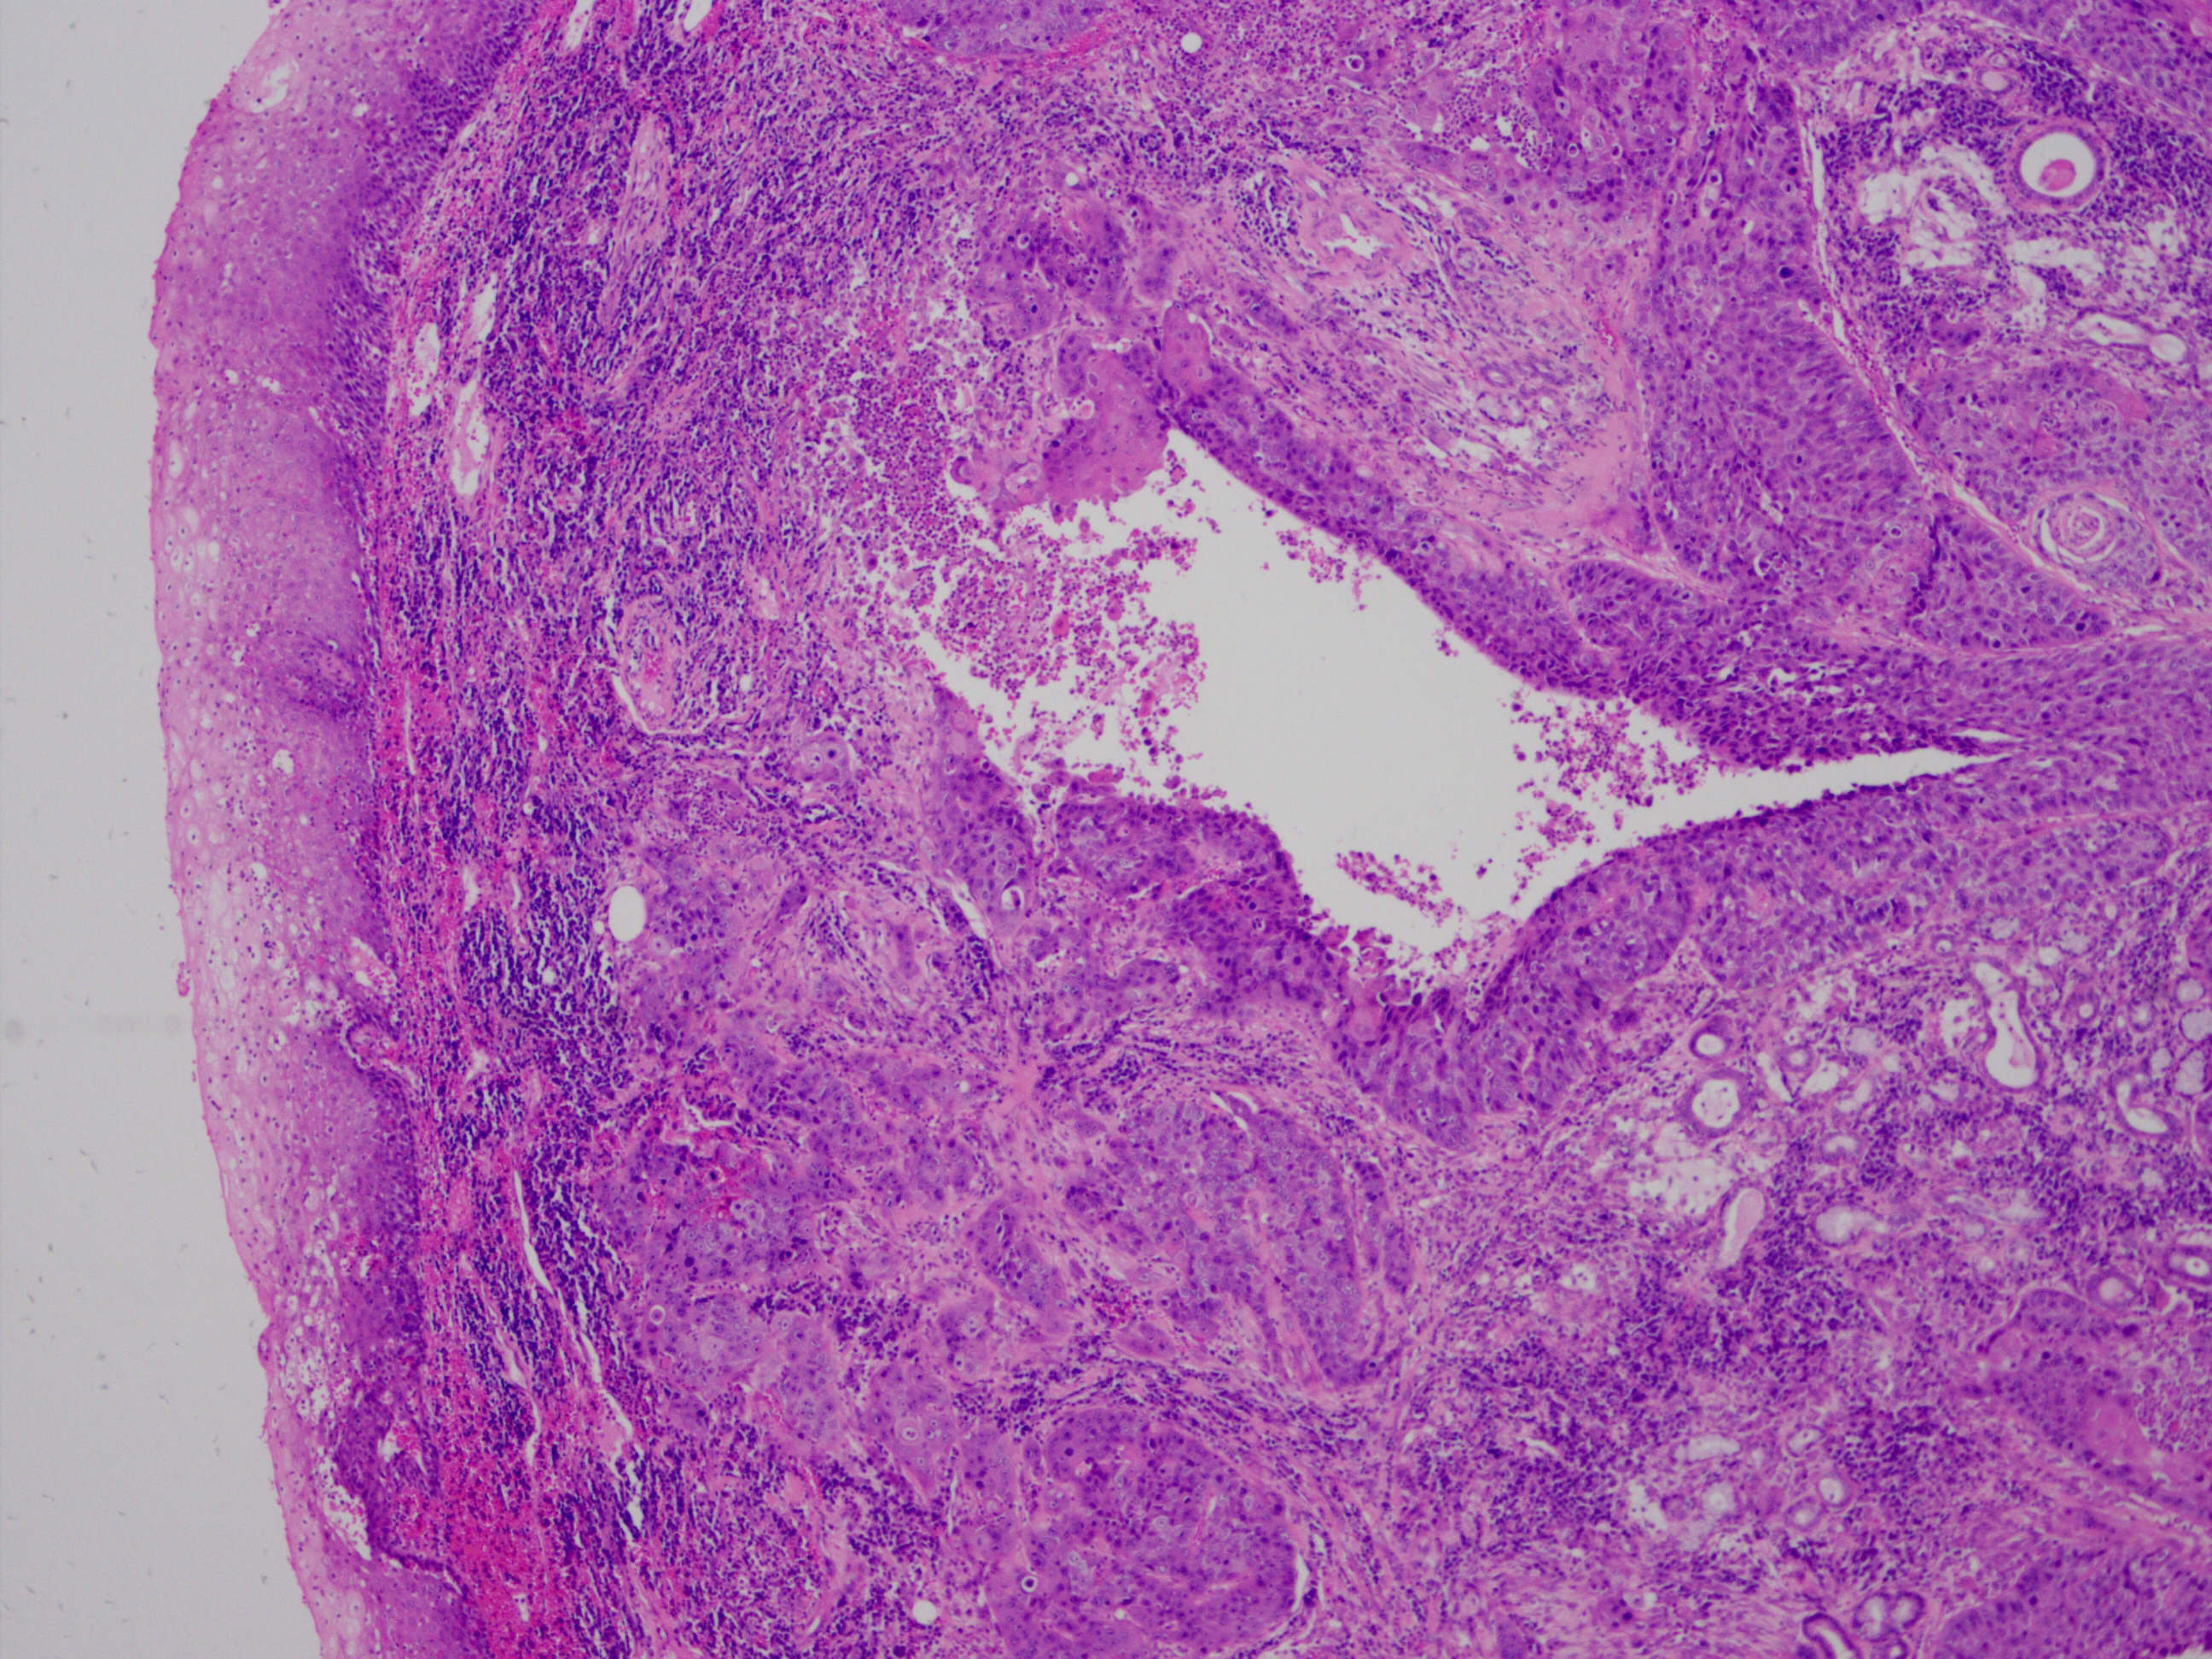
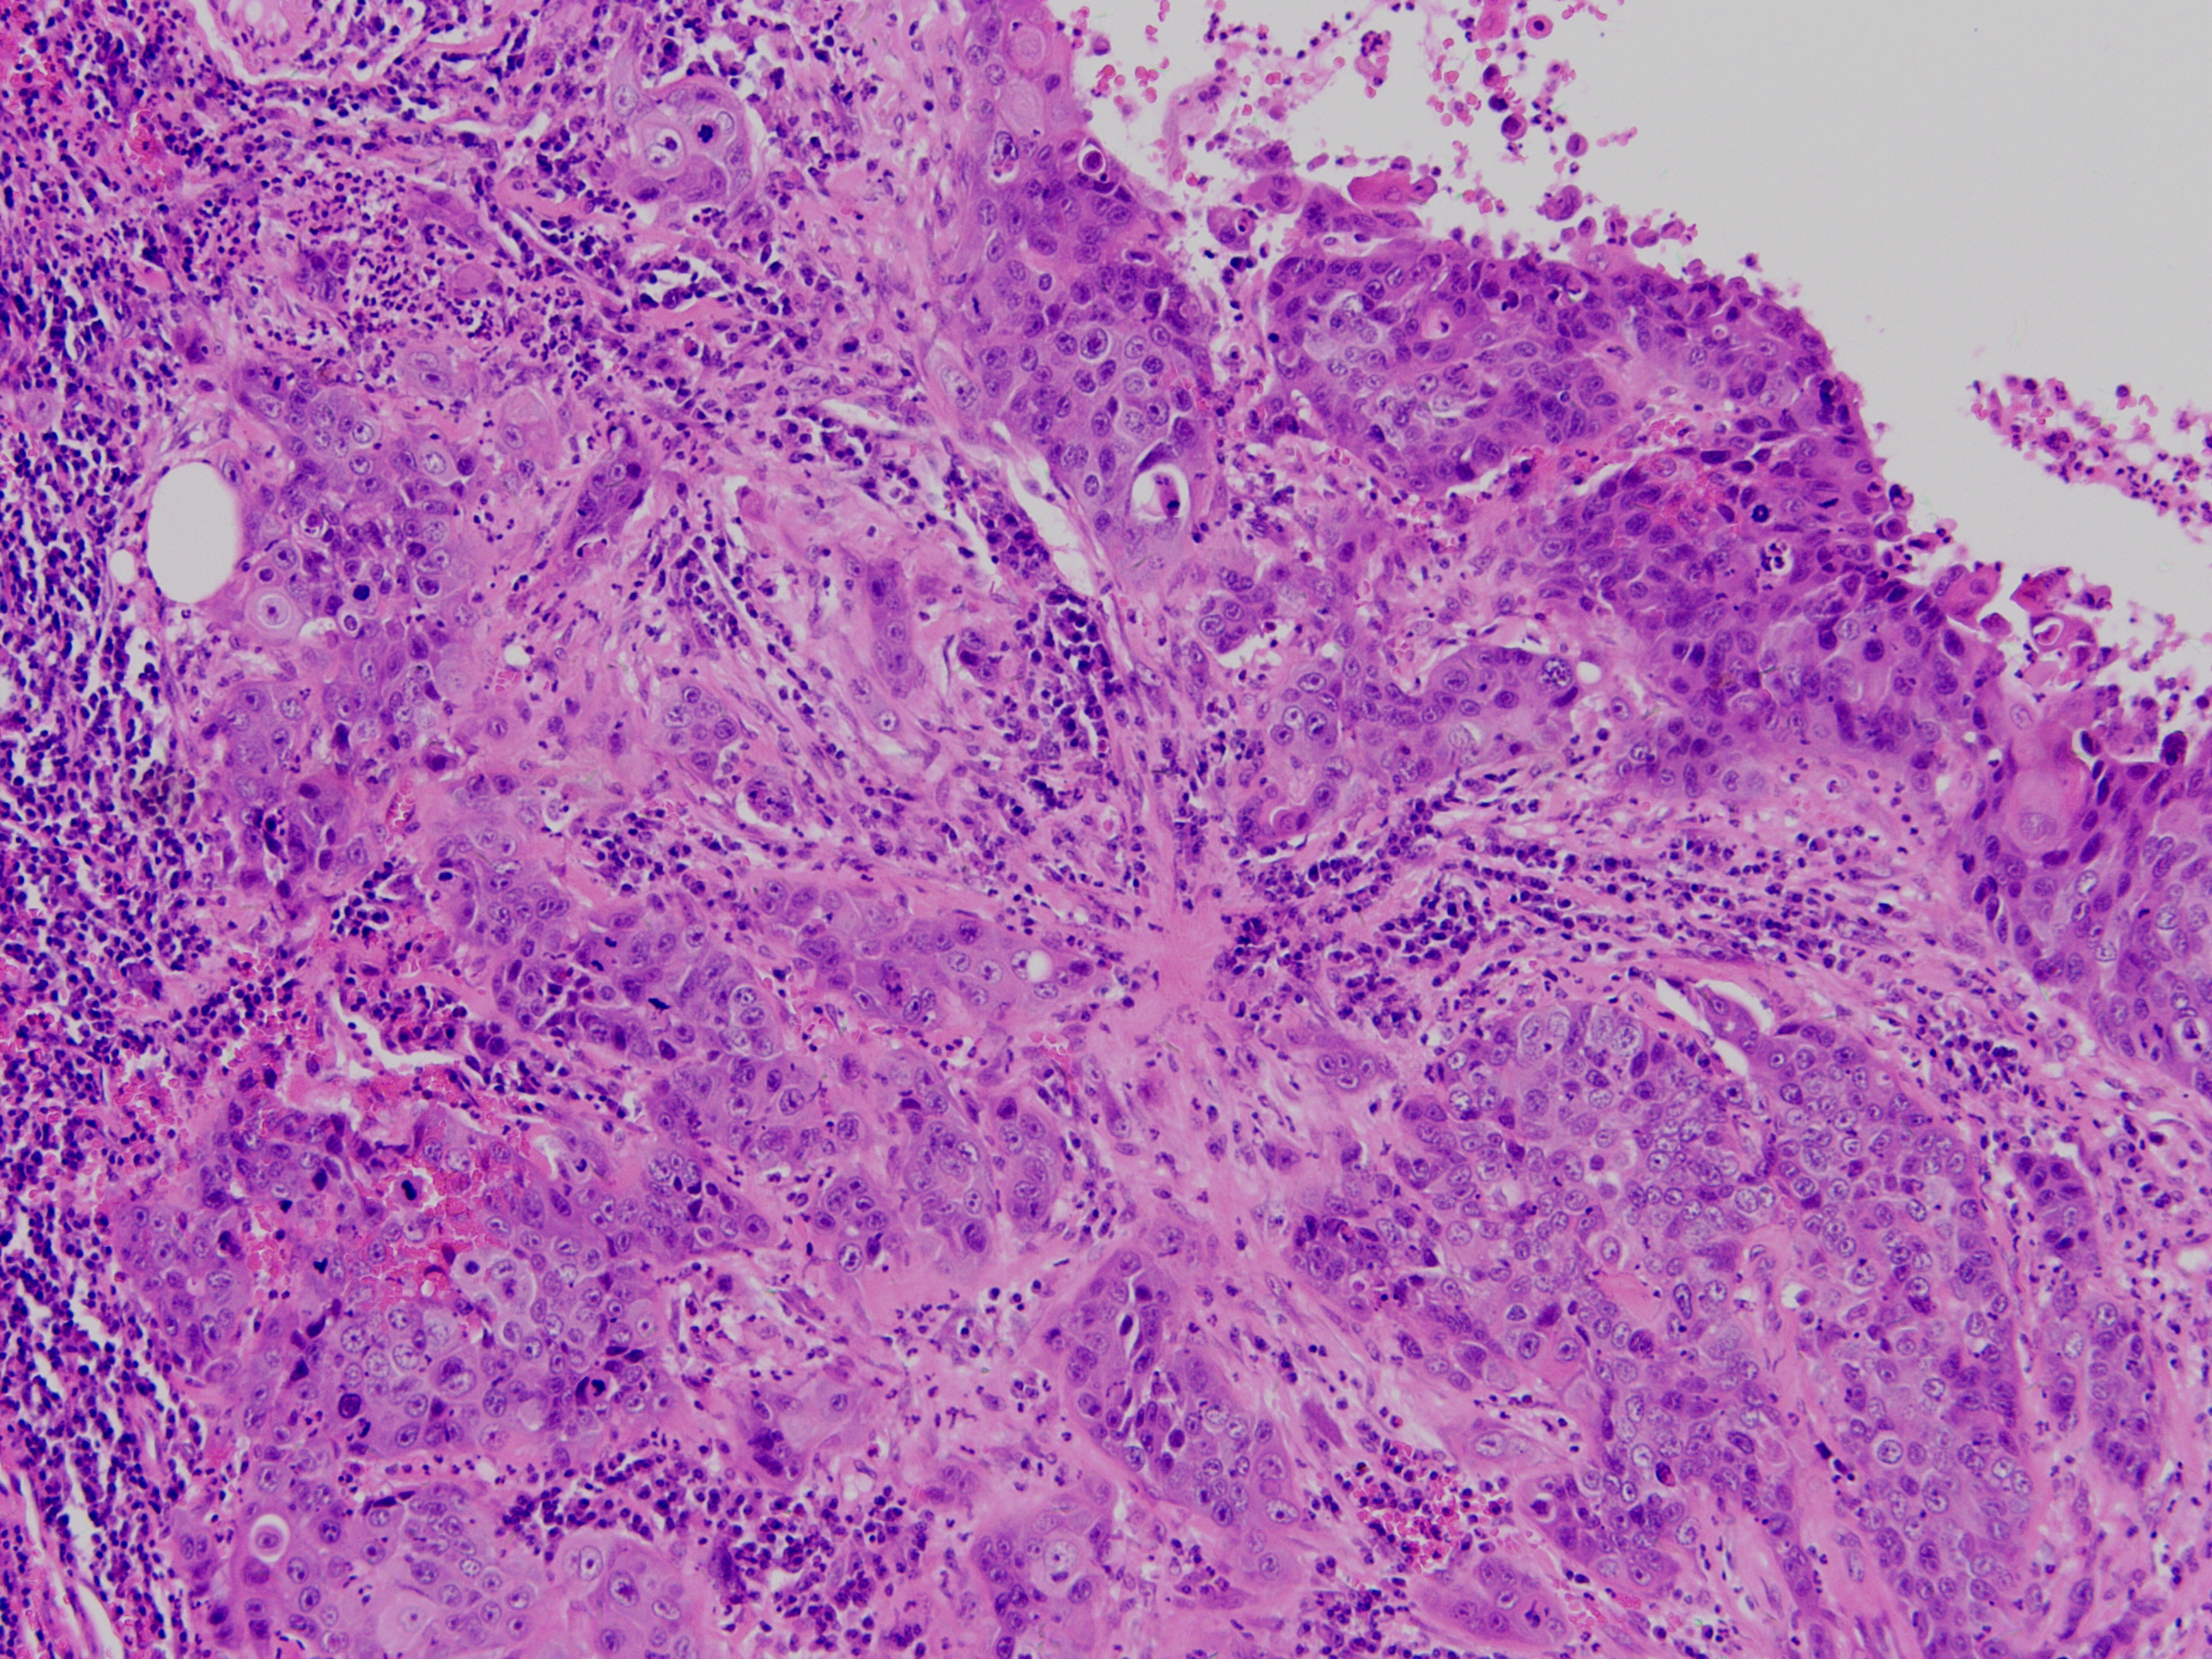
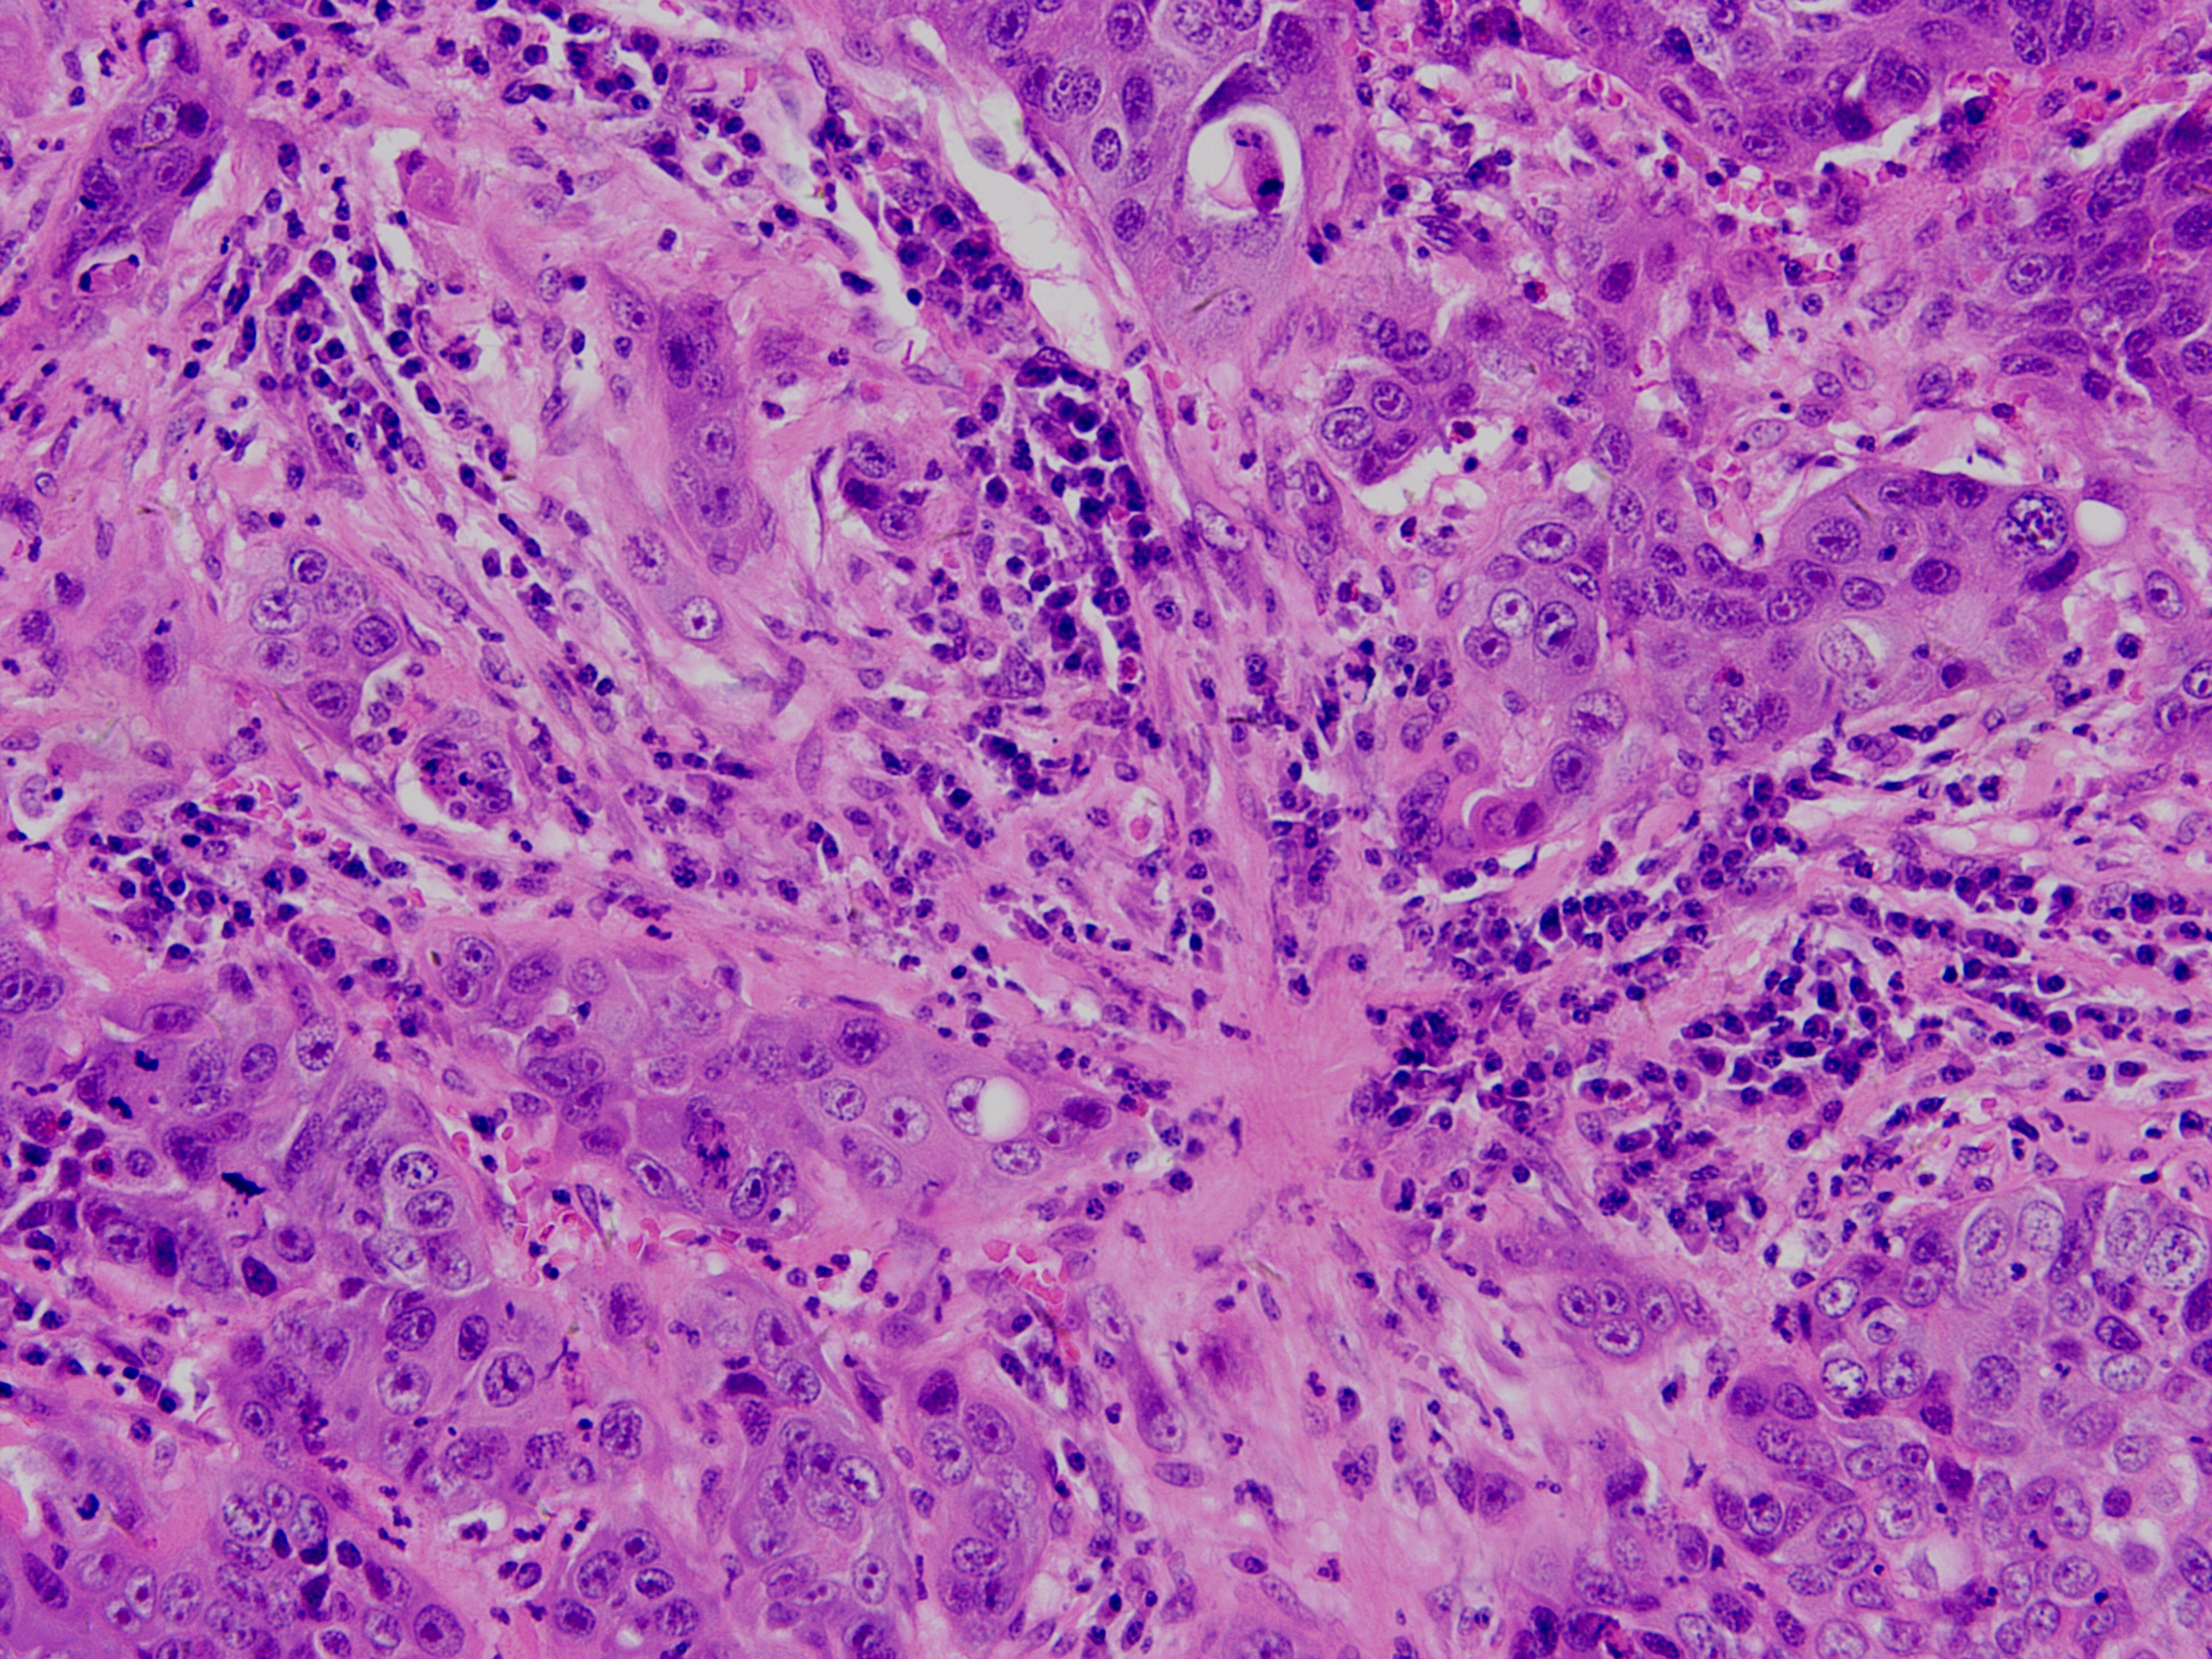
Hematoxylin and eosin section from the tongue, with the lesion photographed through the microscope at ×40, ×100 and ×200, in that order.
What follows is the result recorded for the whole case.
The patient's tumor was reported as moderately differentiated squamous cell carcinoma (G2).